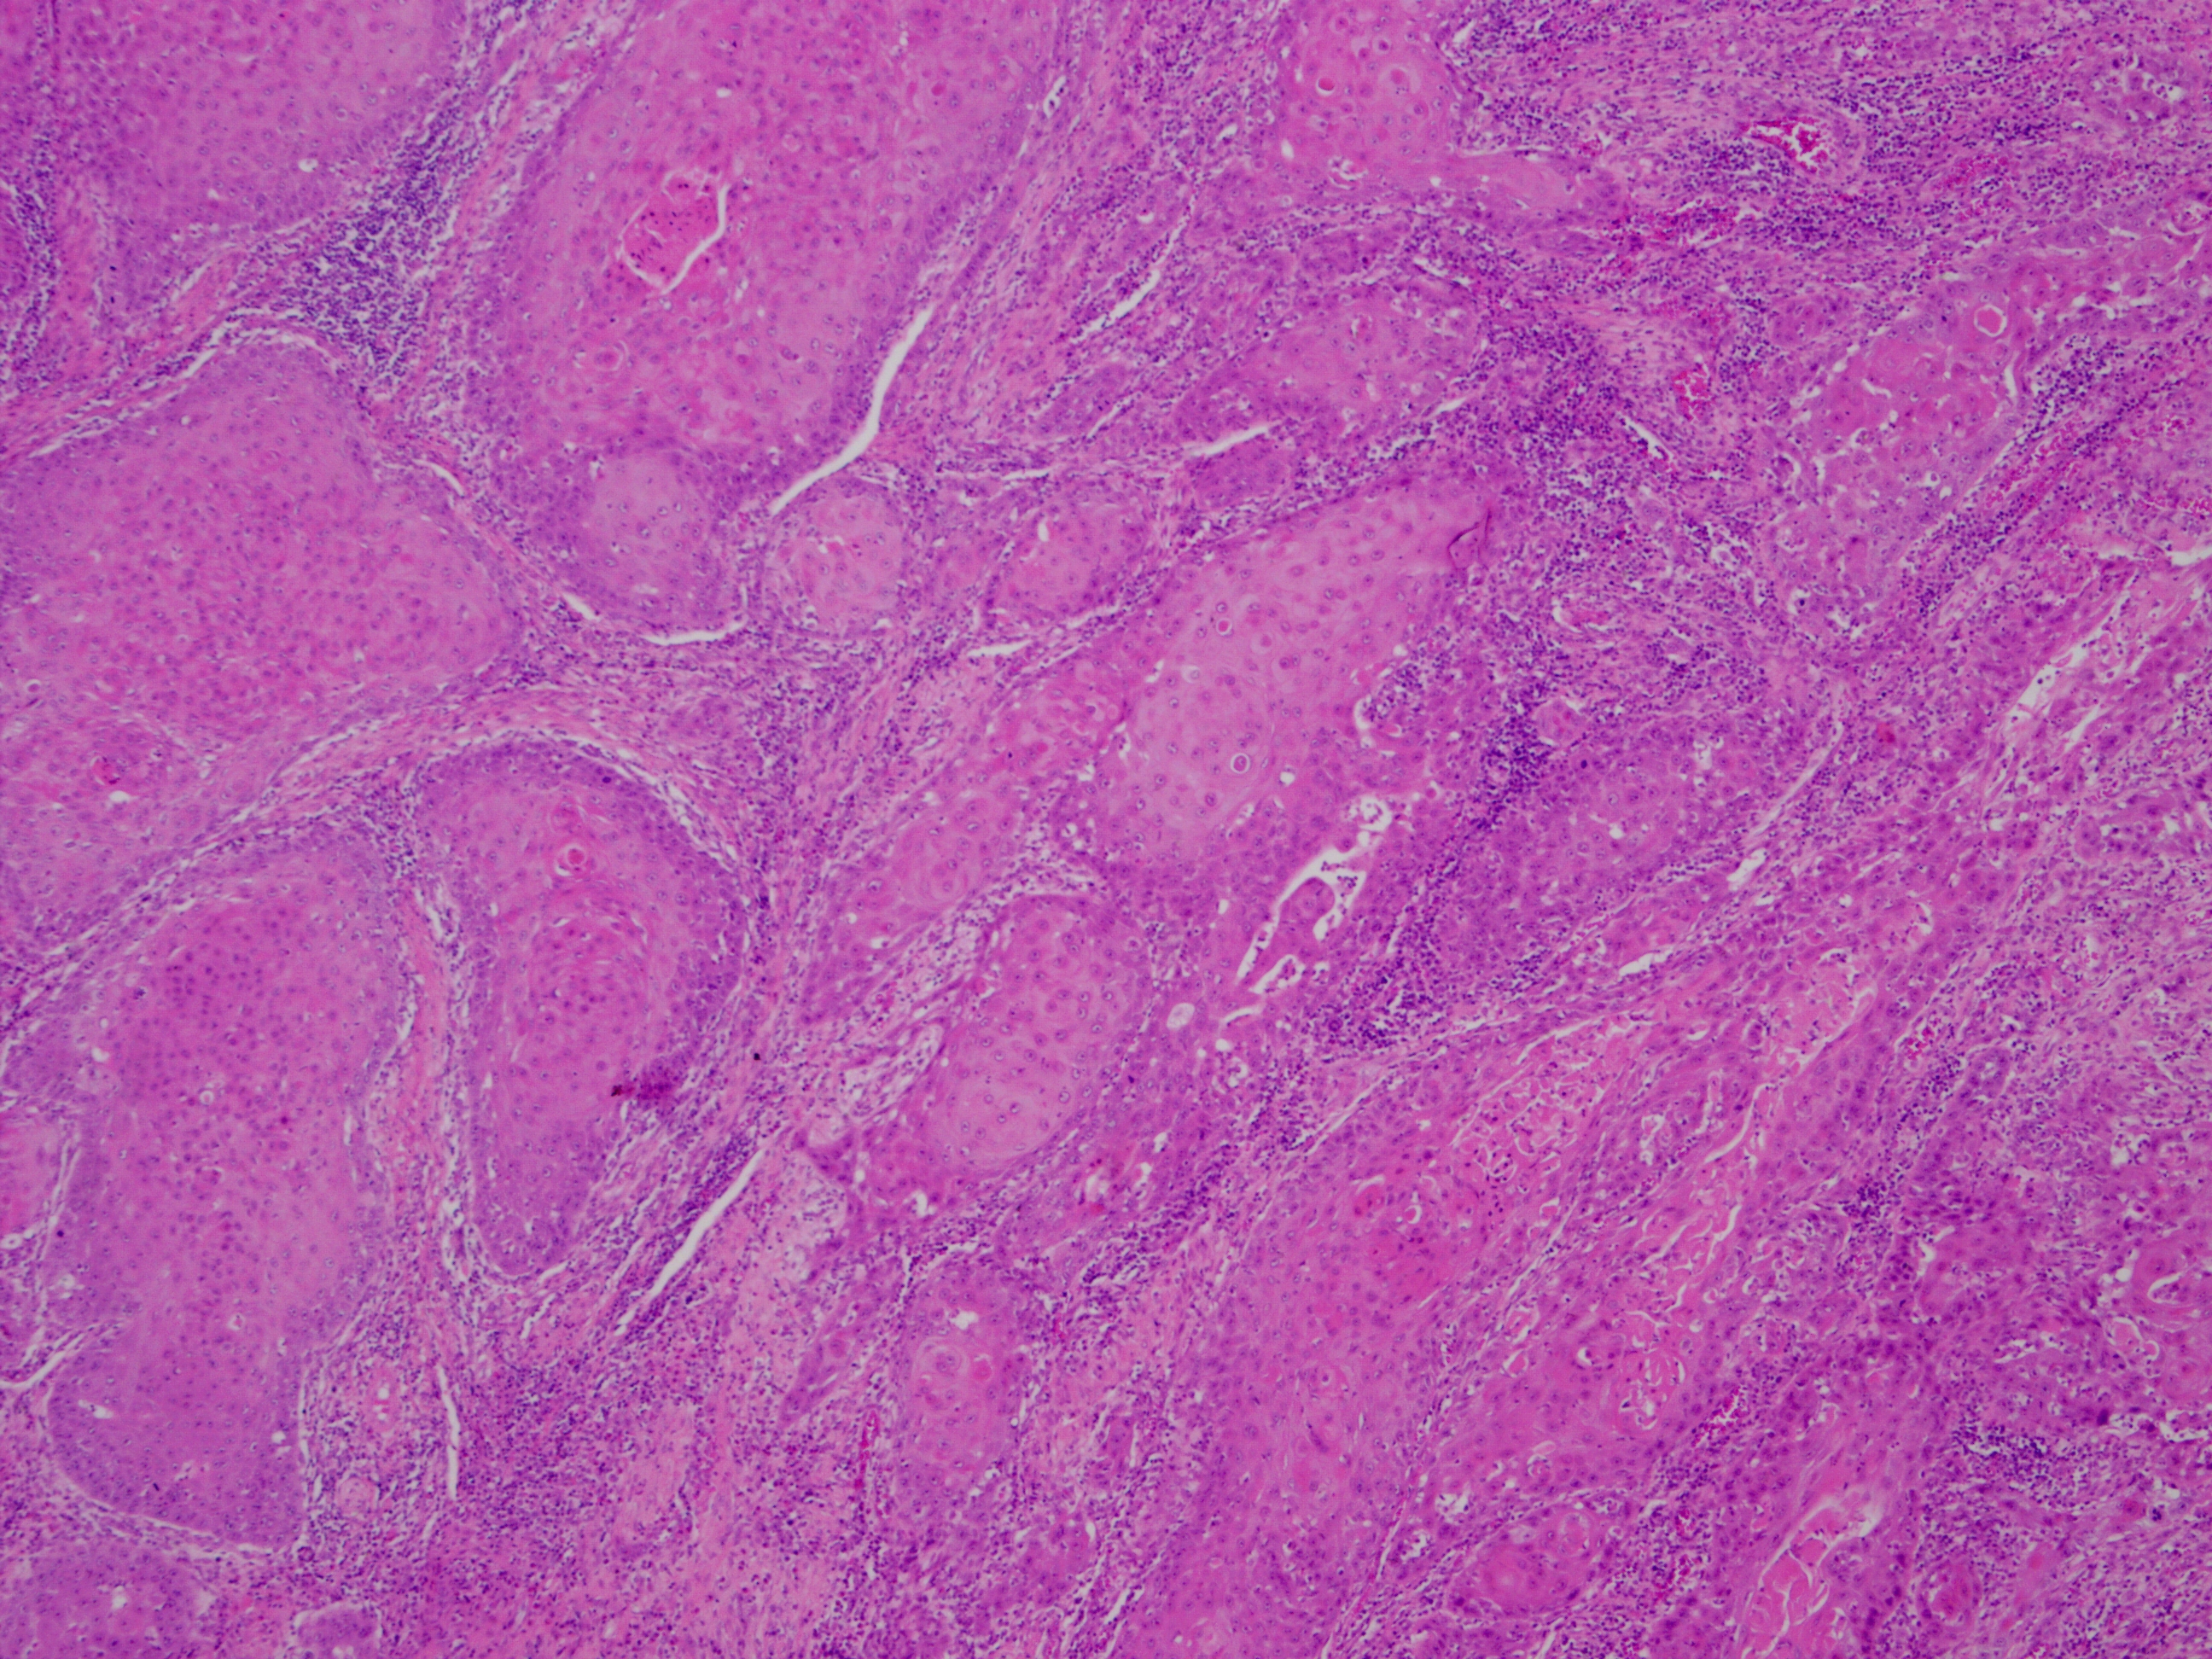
(H&E, original magnification ×40)
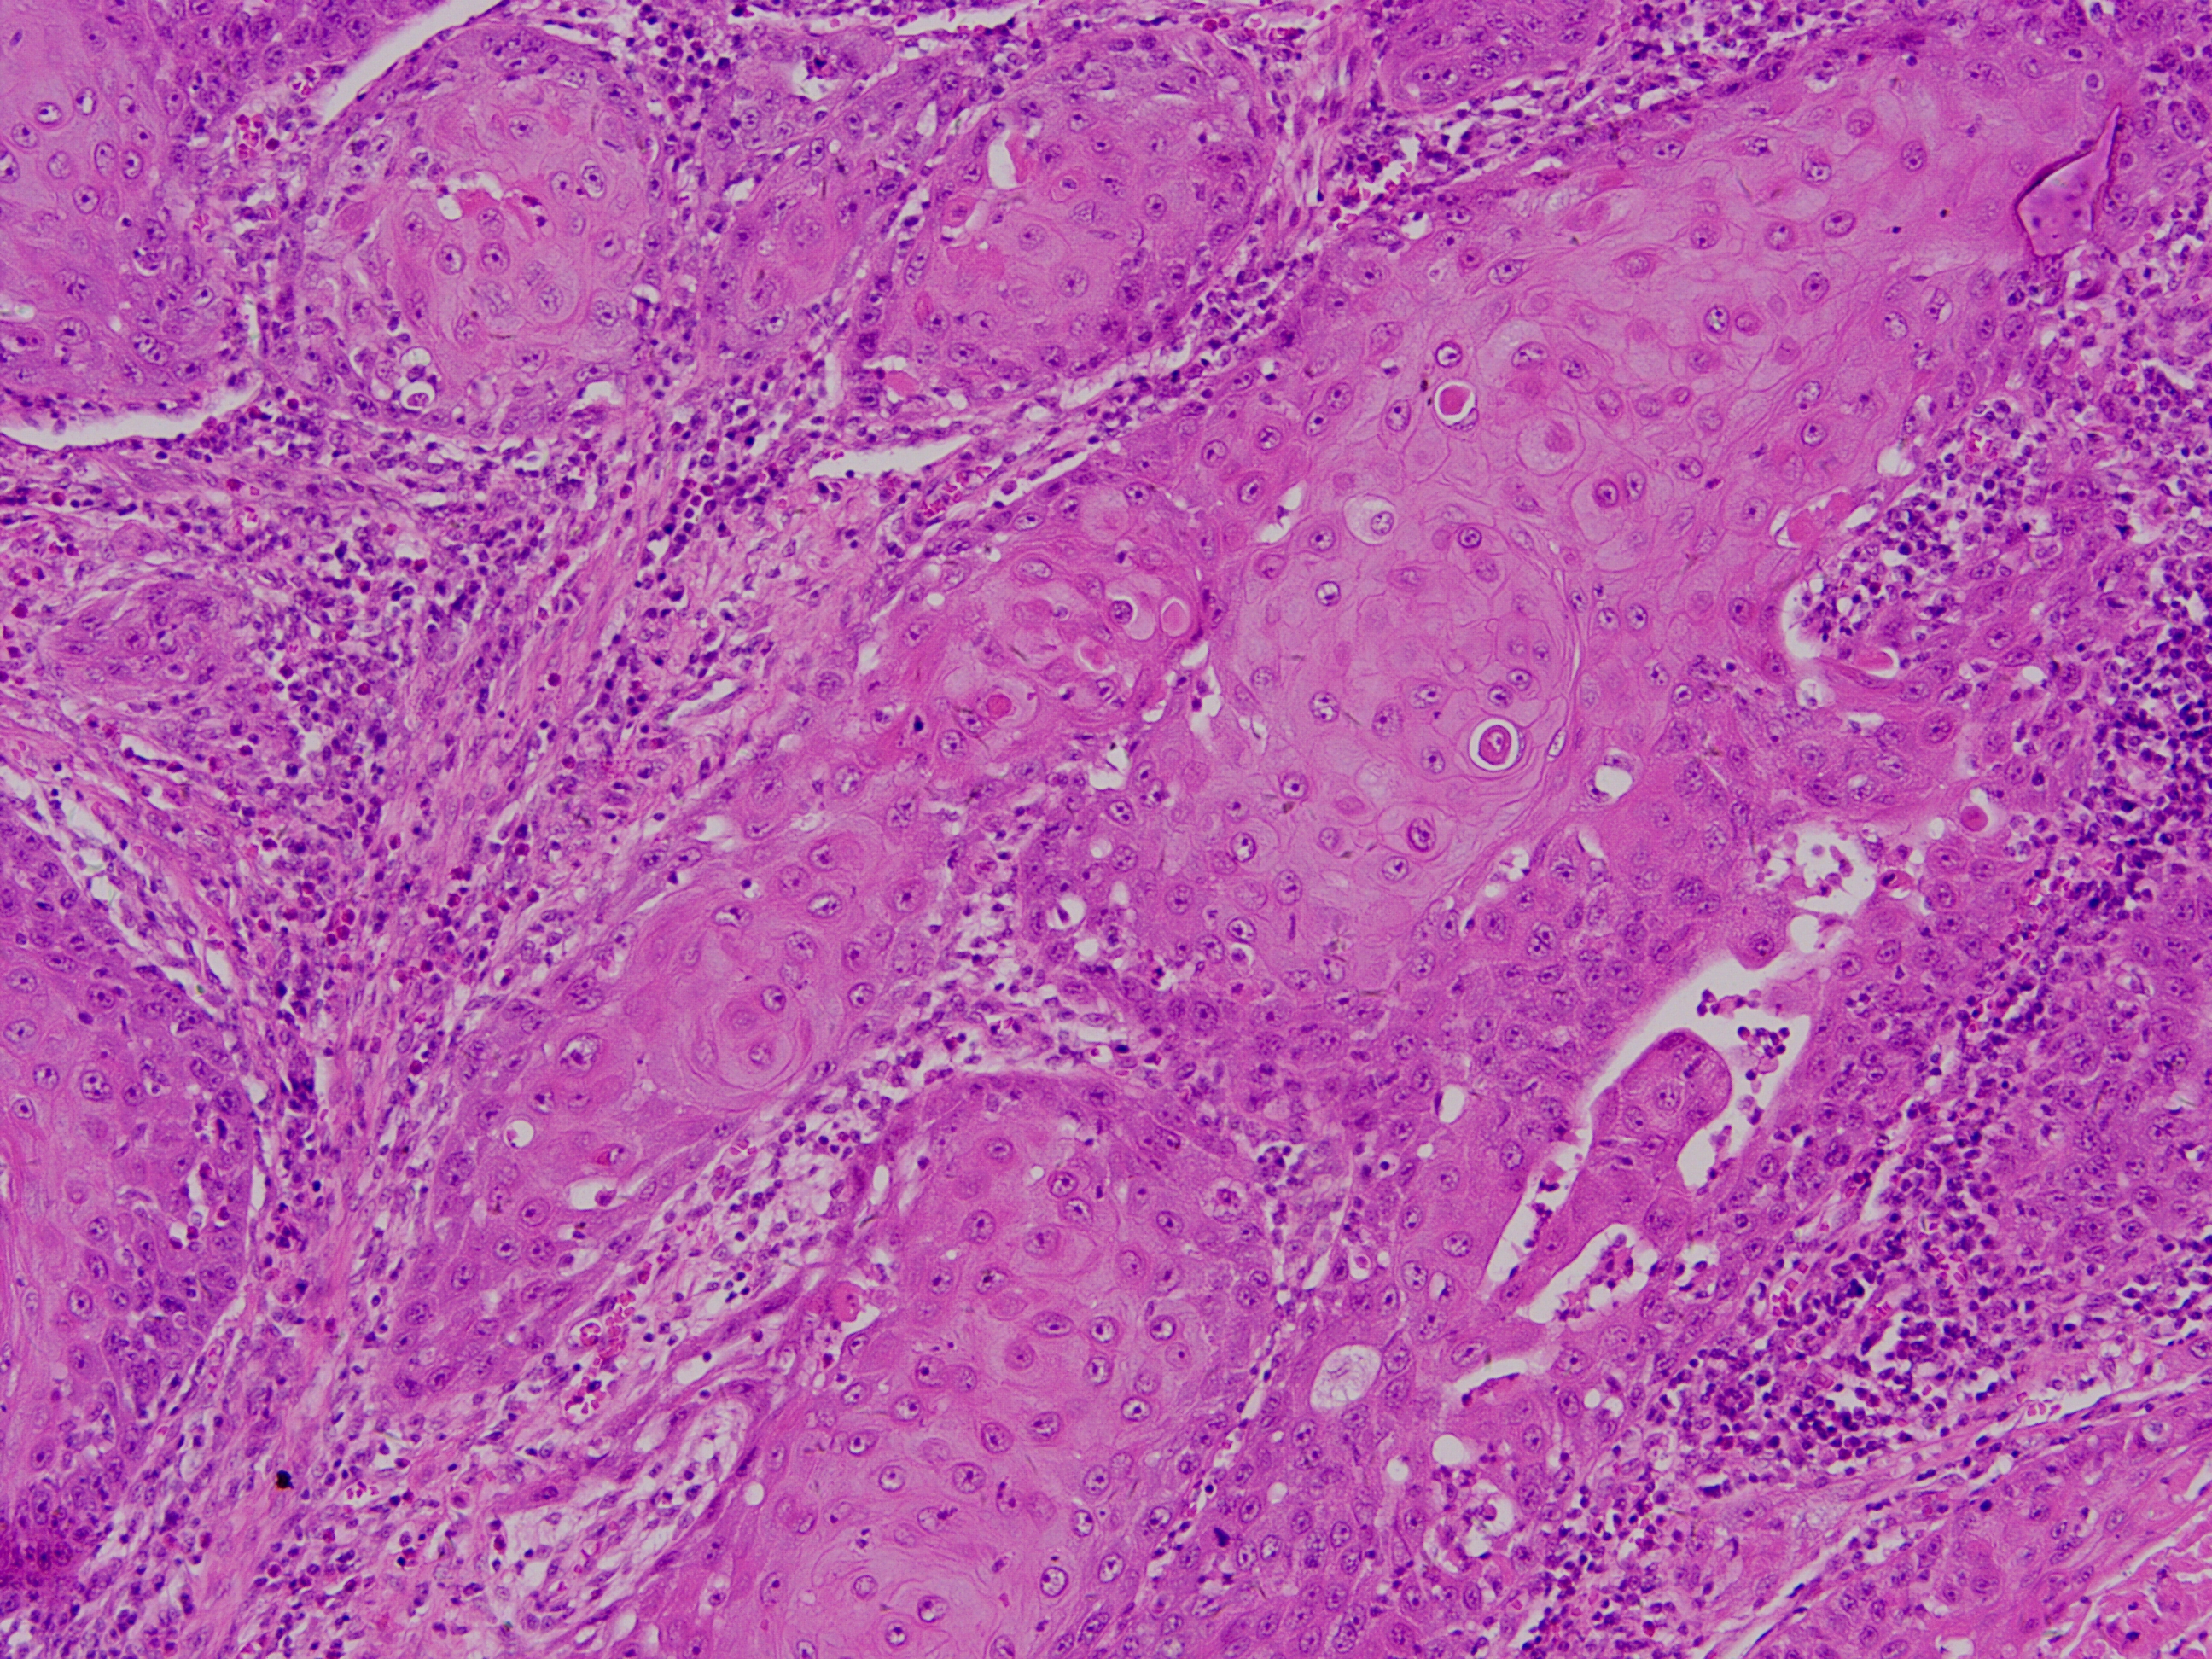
(H&E, original magnification ×100)
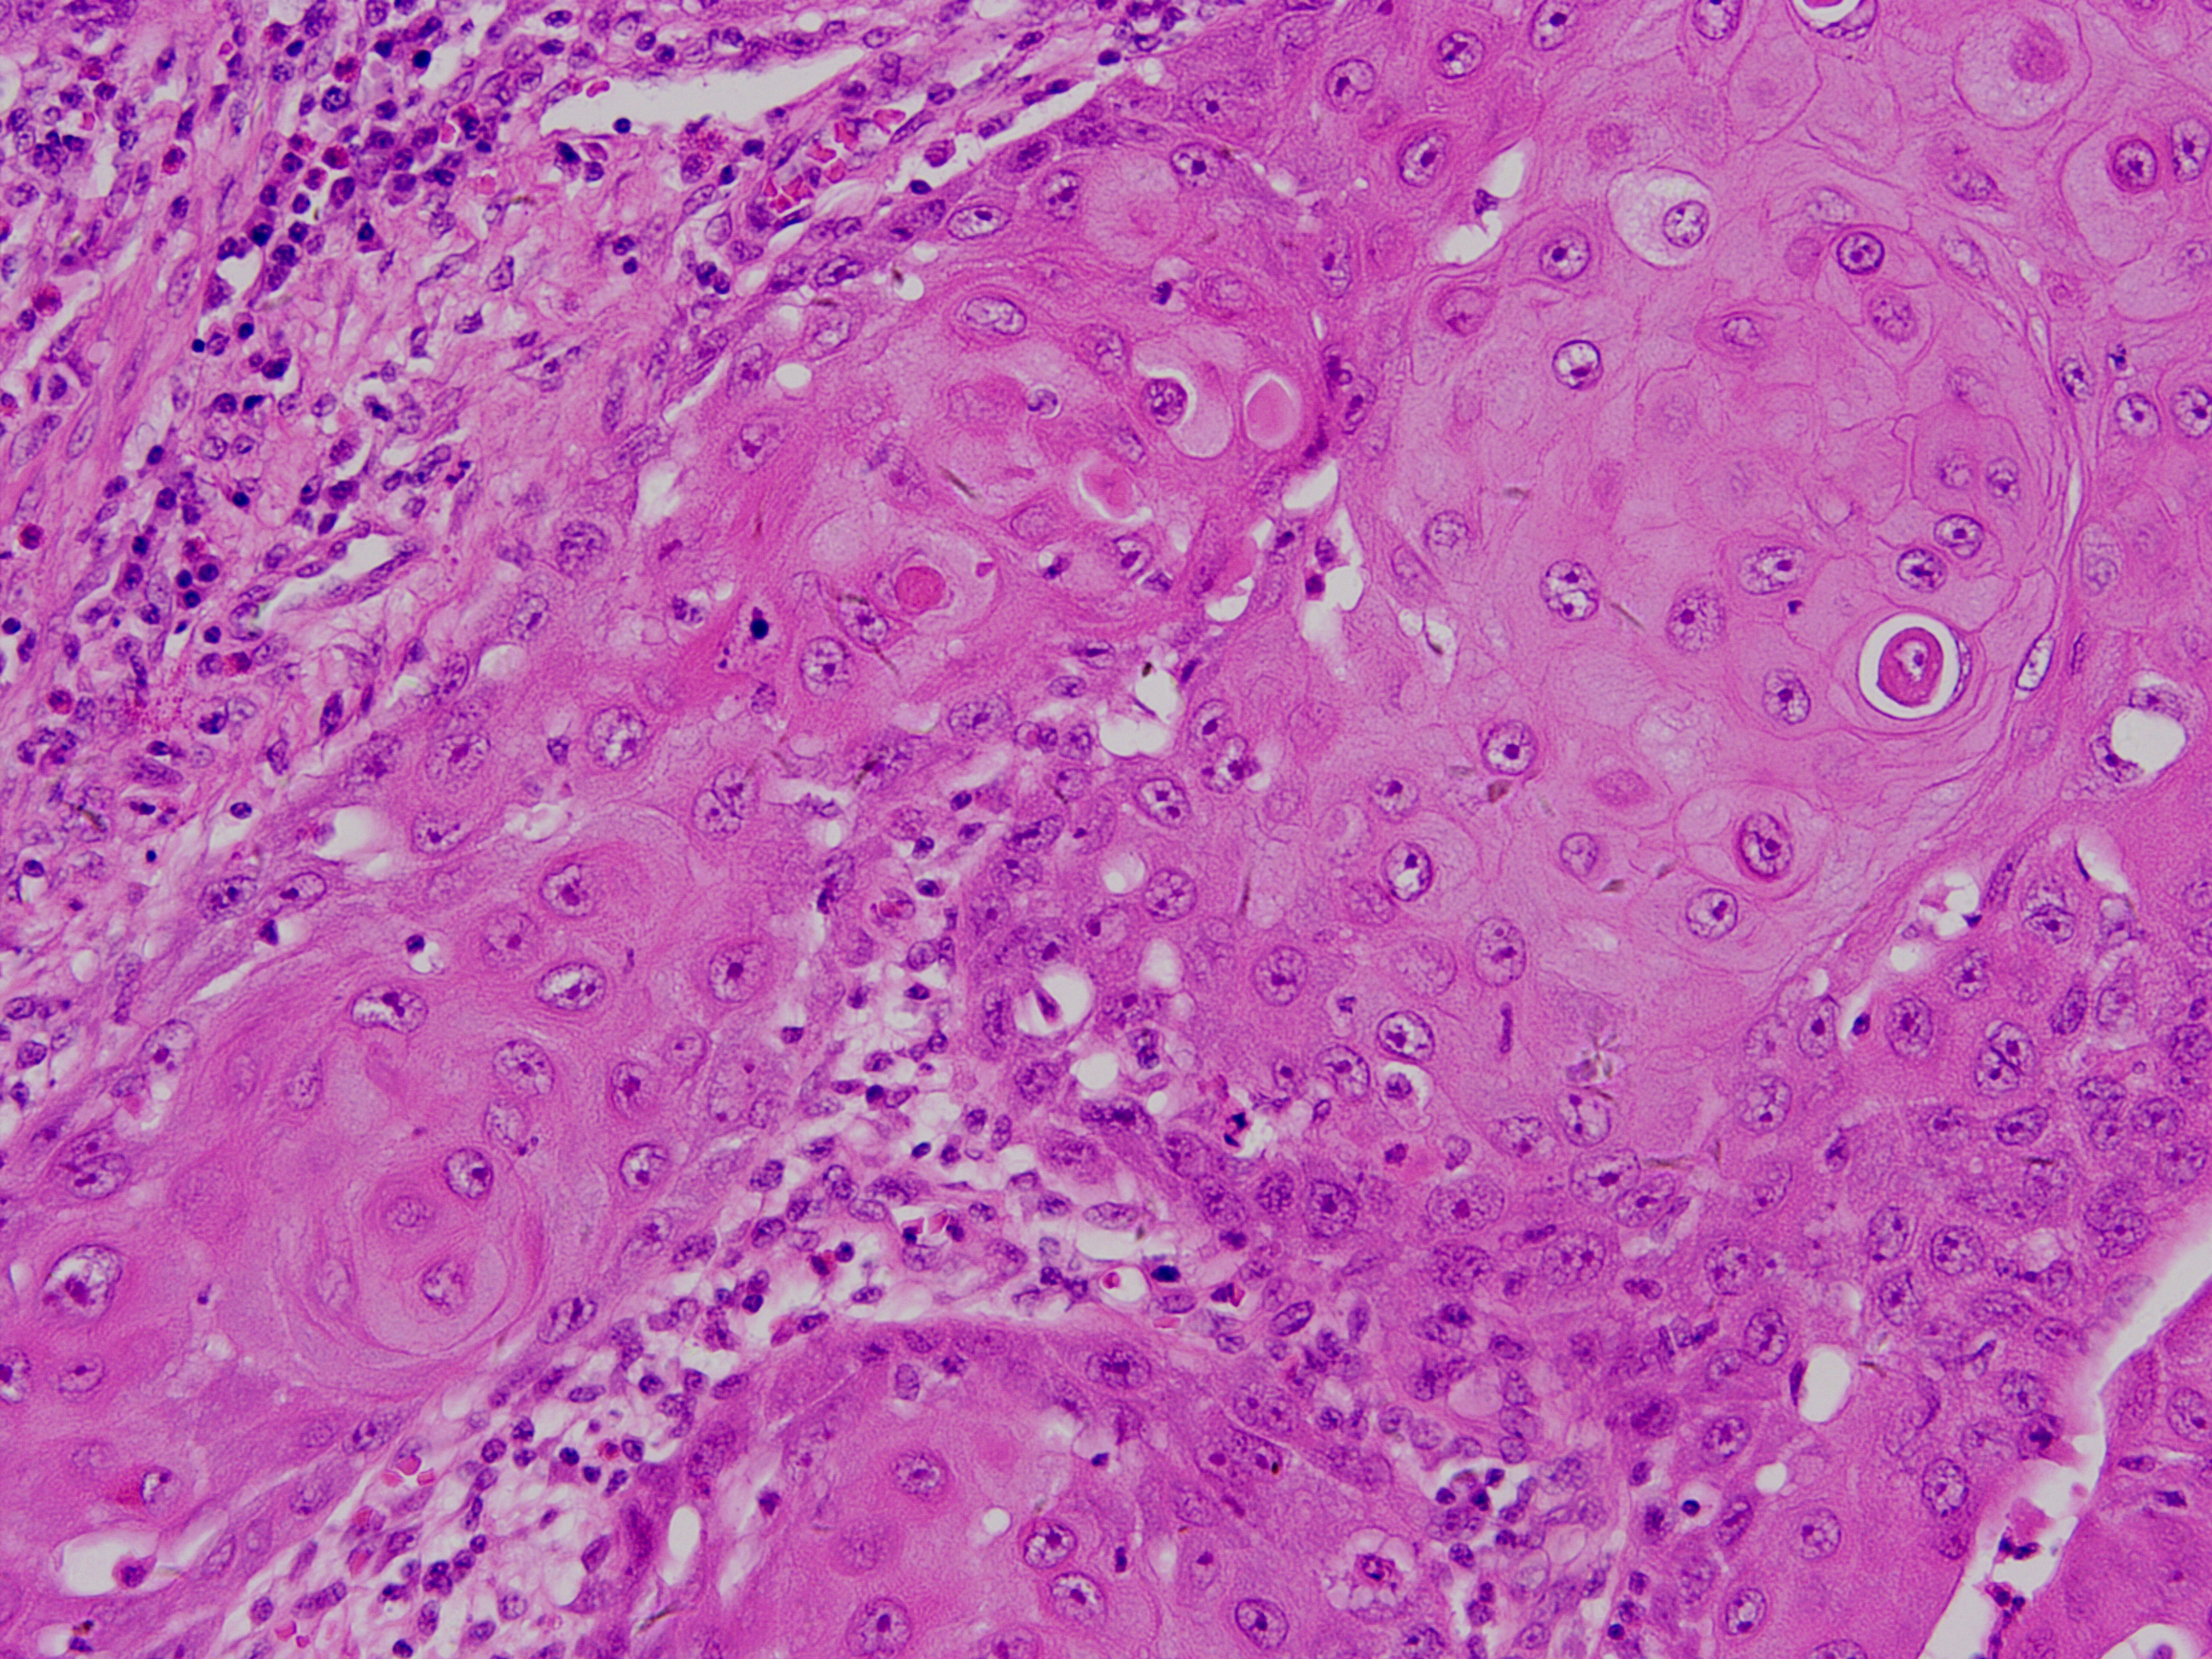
(H&E, original magnification ×200)
Paraffin section from the oropharynx or palate, H&E: three views of one area from the central part of the tumor.
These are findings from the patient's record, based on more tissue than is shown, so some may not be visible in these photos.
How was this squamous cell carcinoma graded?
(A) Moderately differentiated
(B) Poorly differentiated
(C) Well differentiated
Well differentiated (option C).
The record also documents lymph node metastasis. There is no record of intravascular tumor emboli or perineural invasion. The surgical margin was recorded as negative.